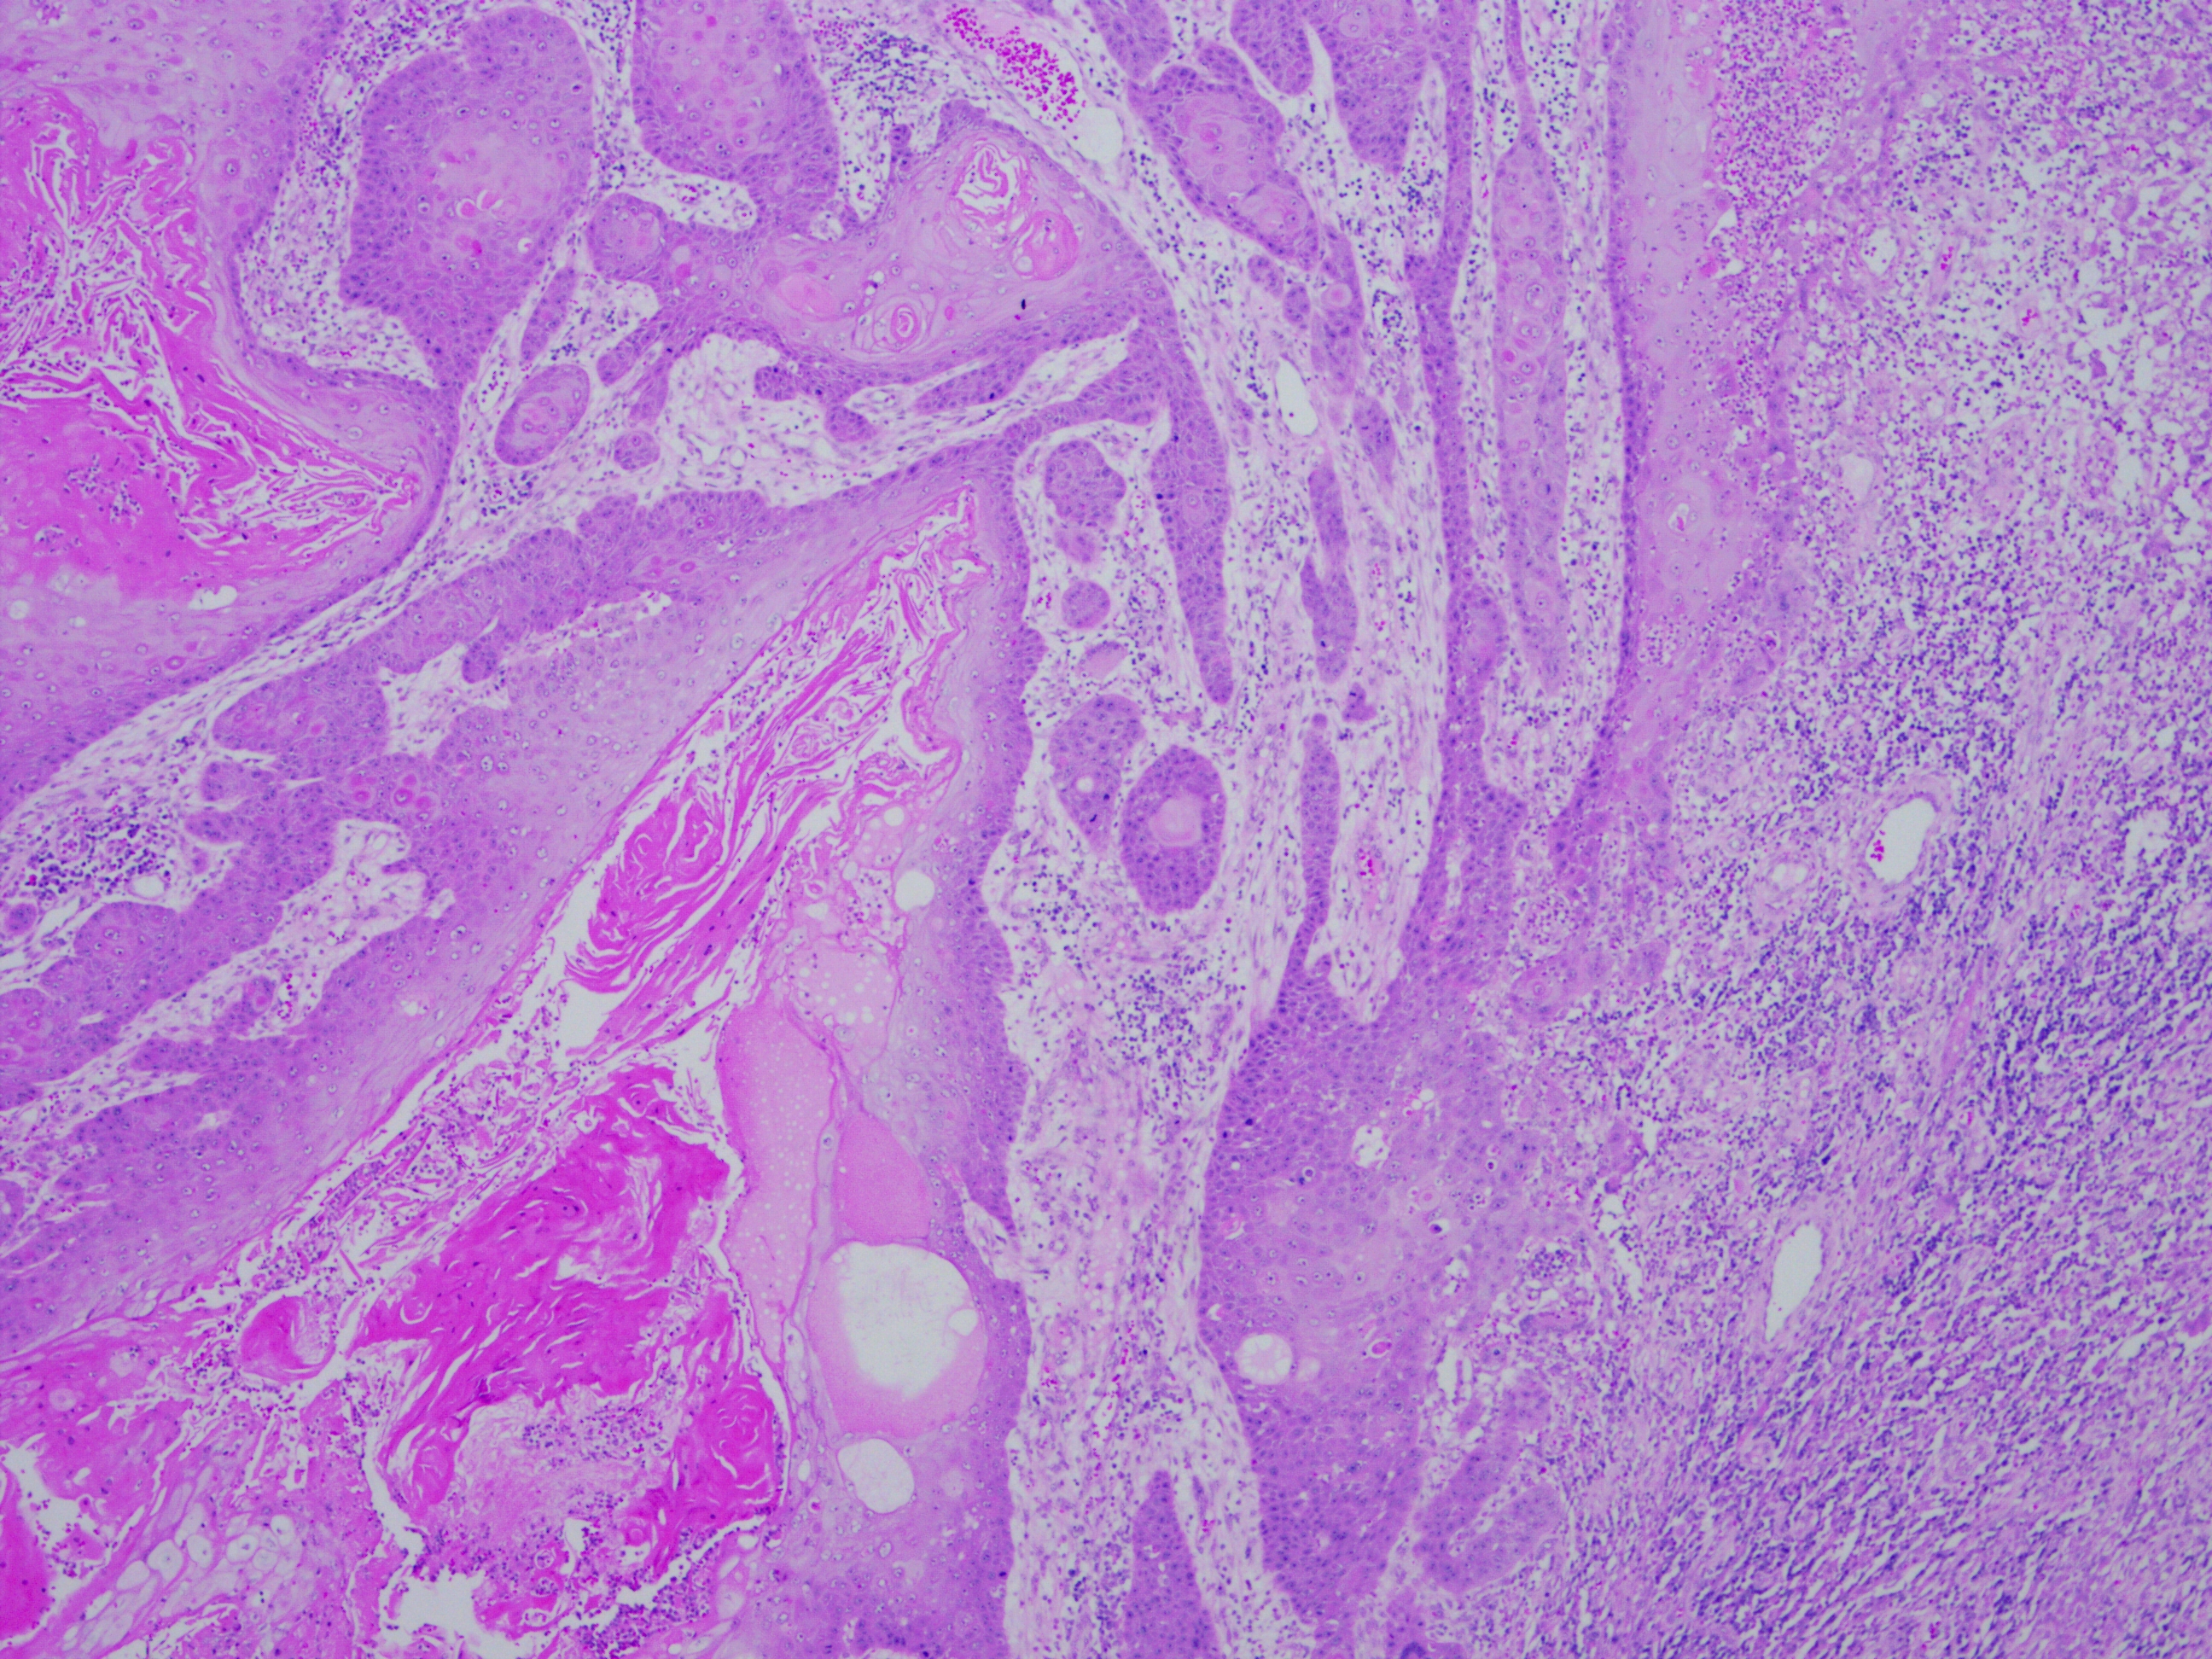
View 1: 4x objective.
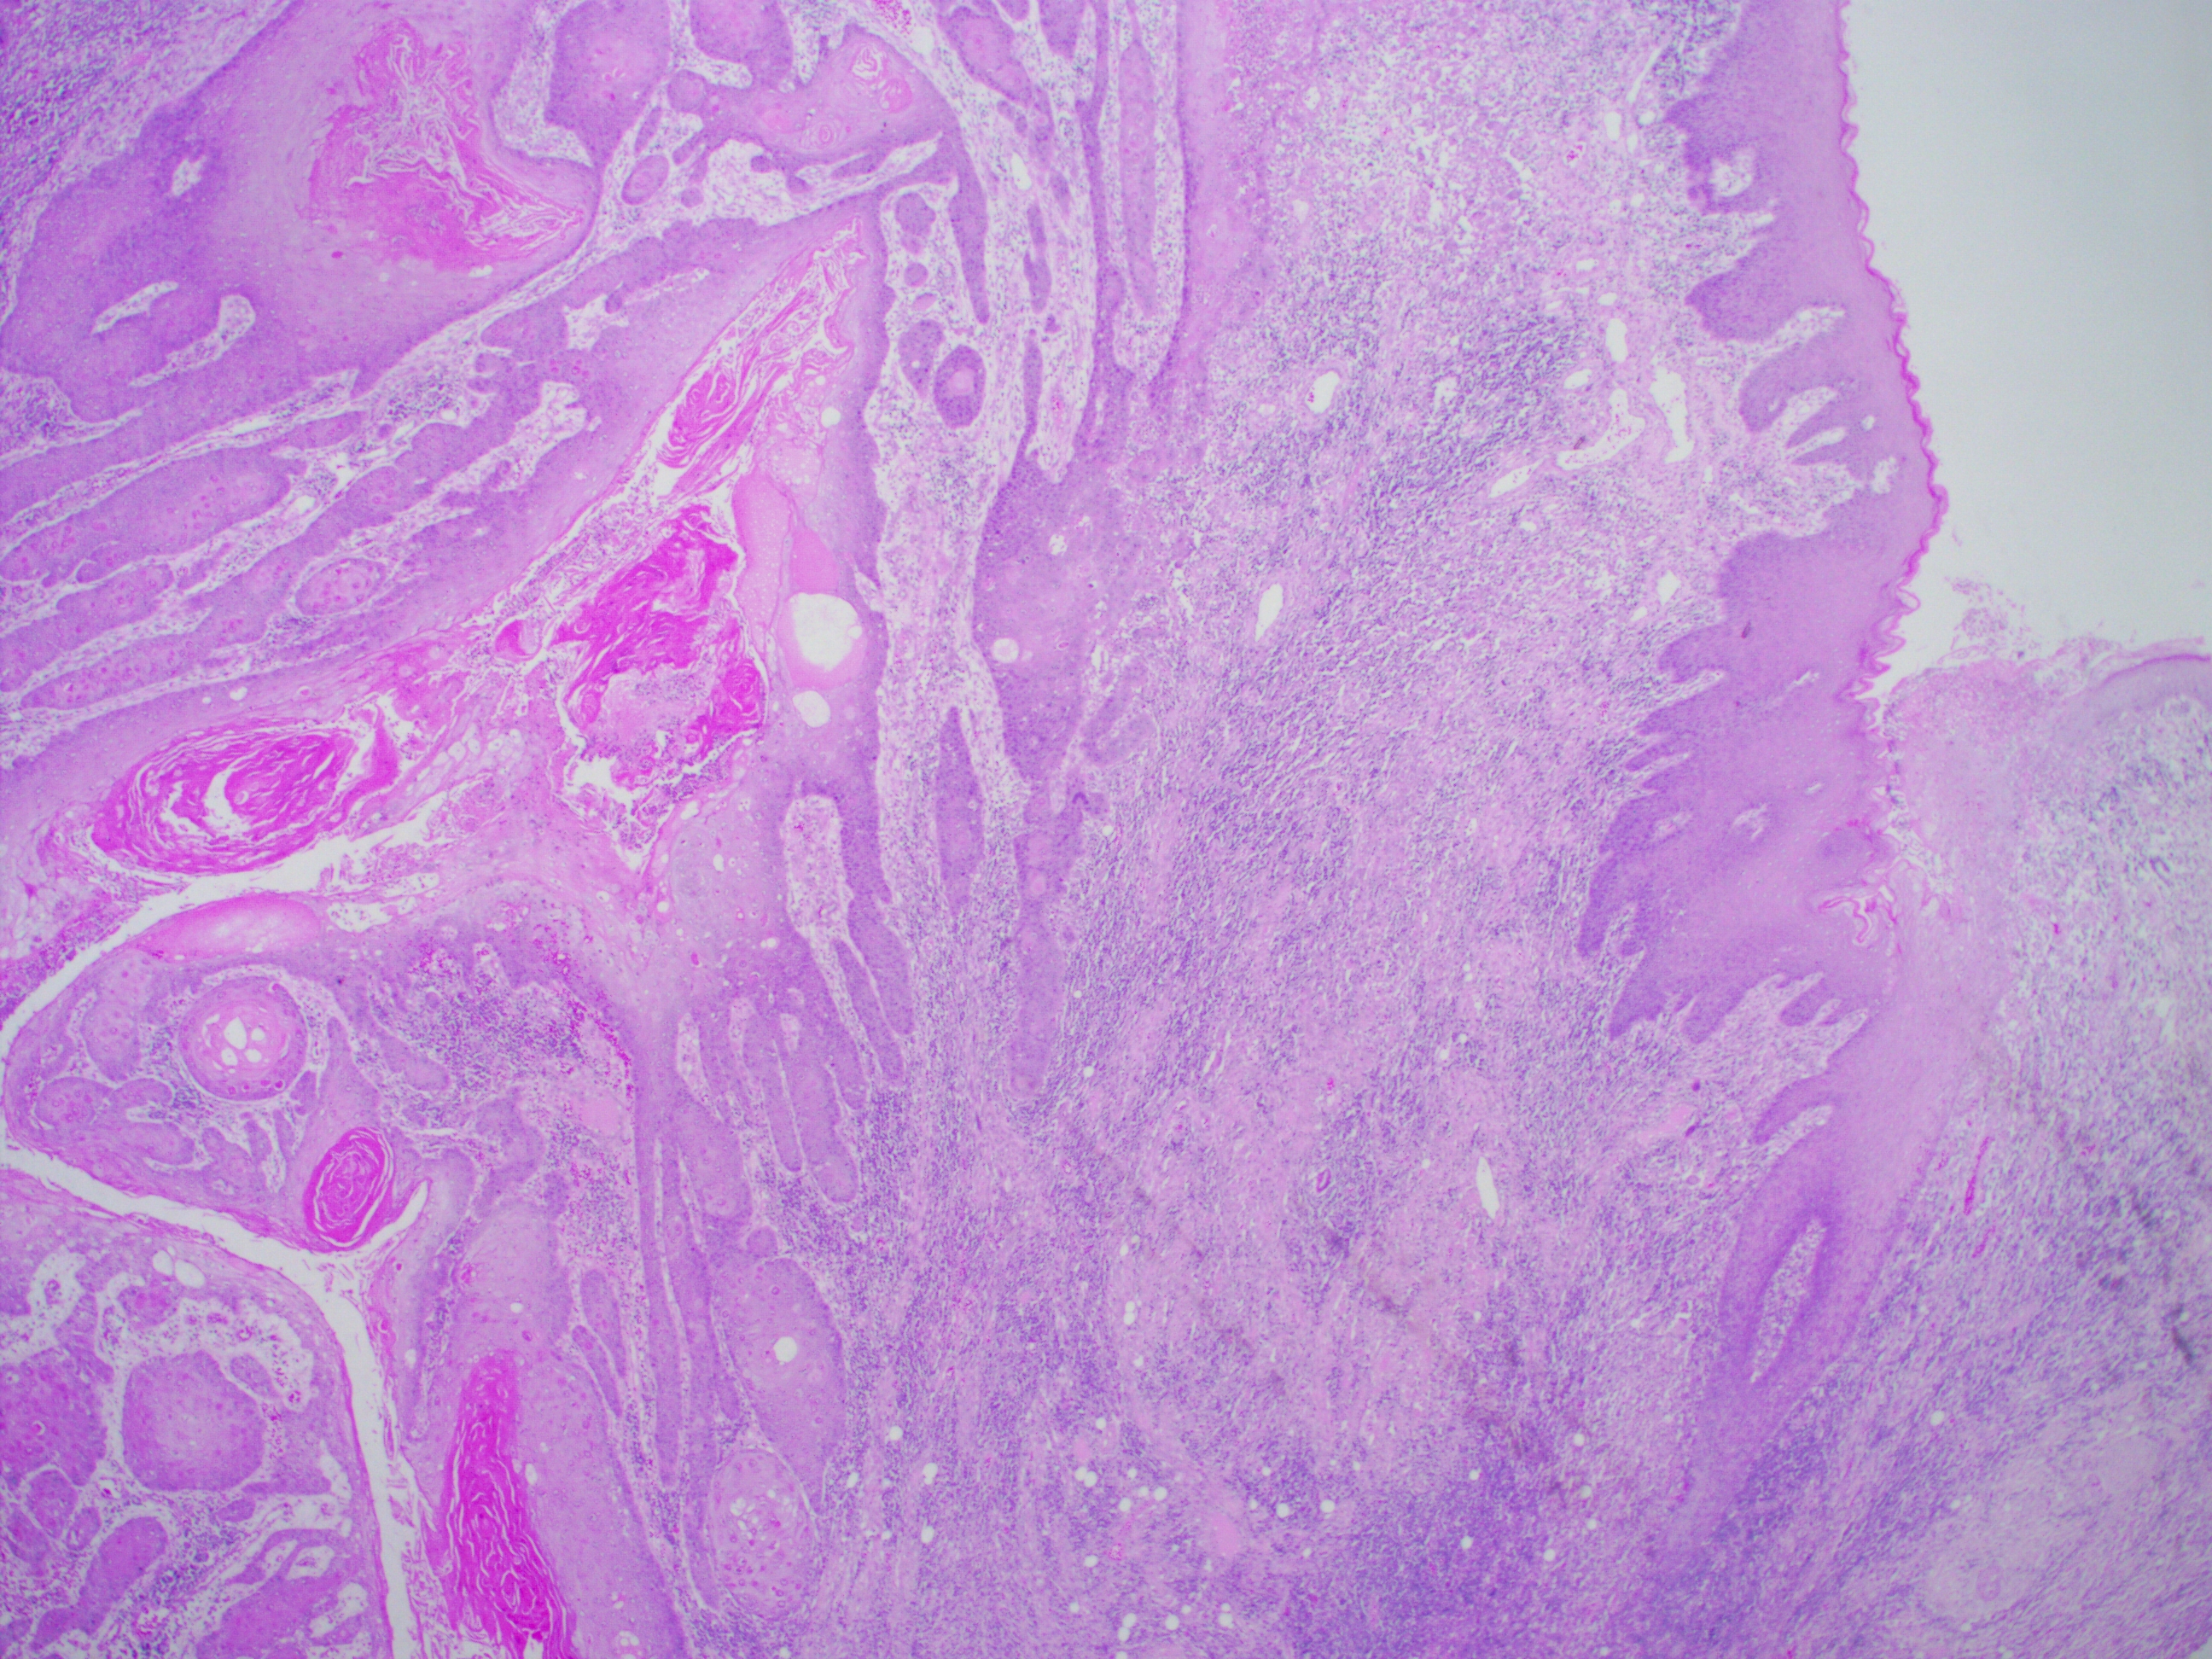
View 2: 2x objective.
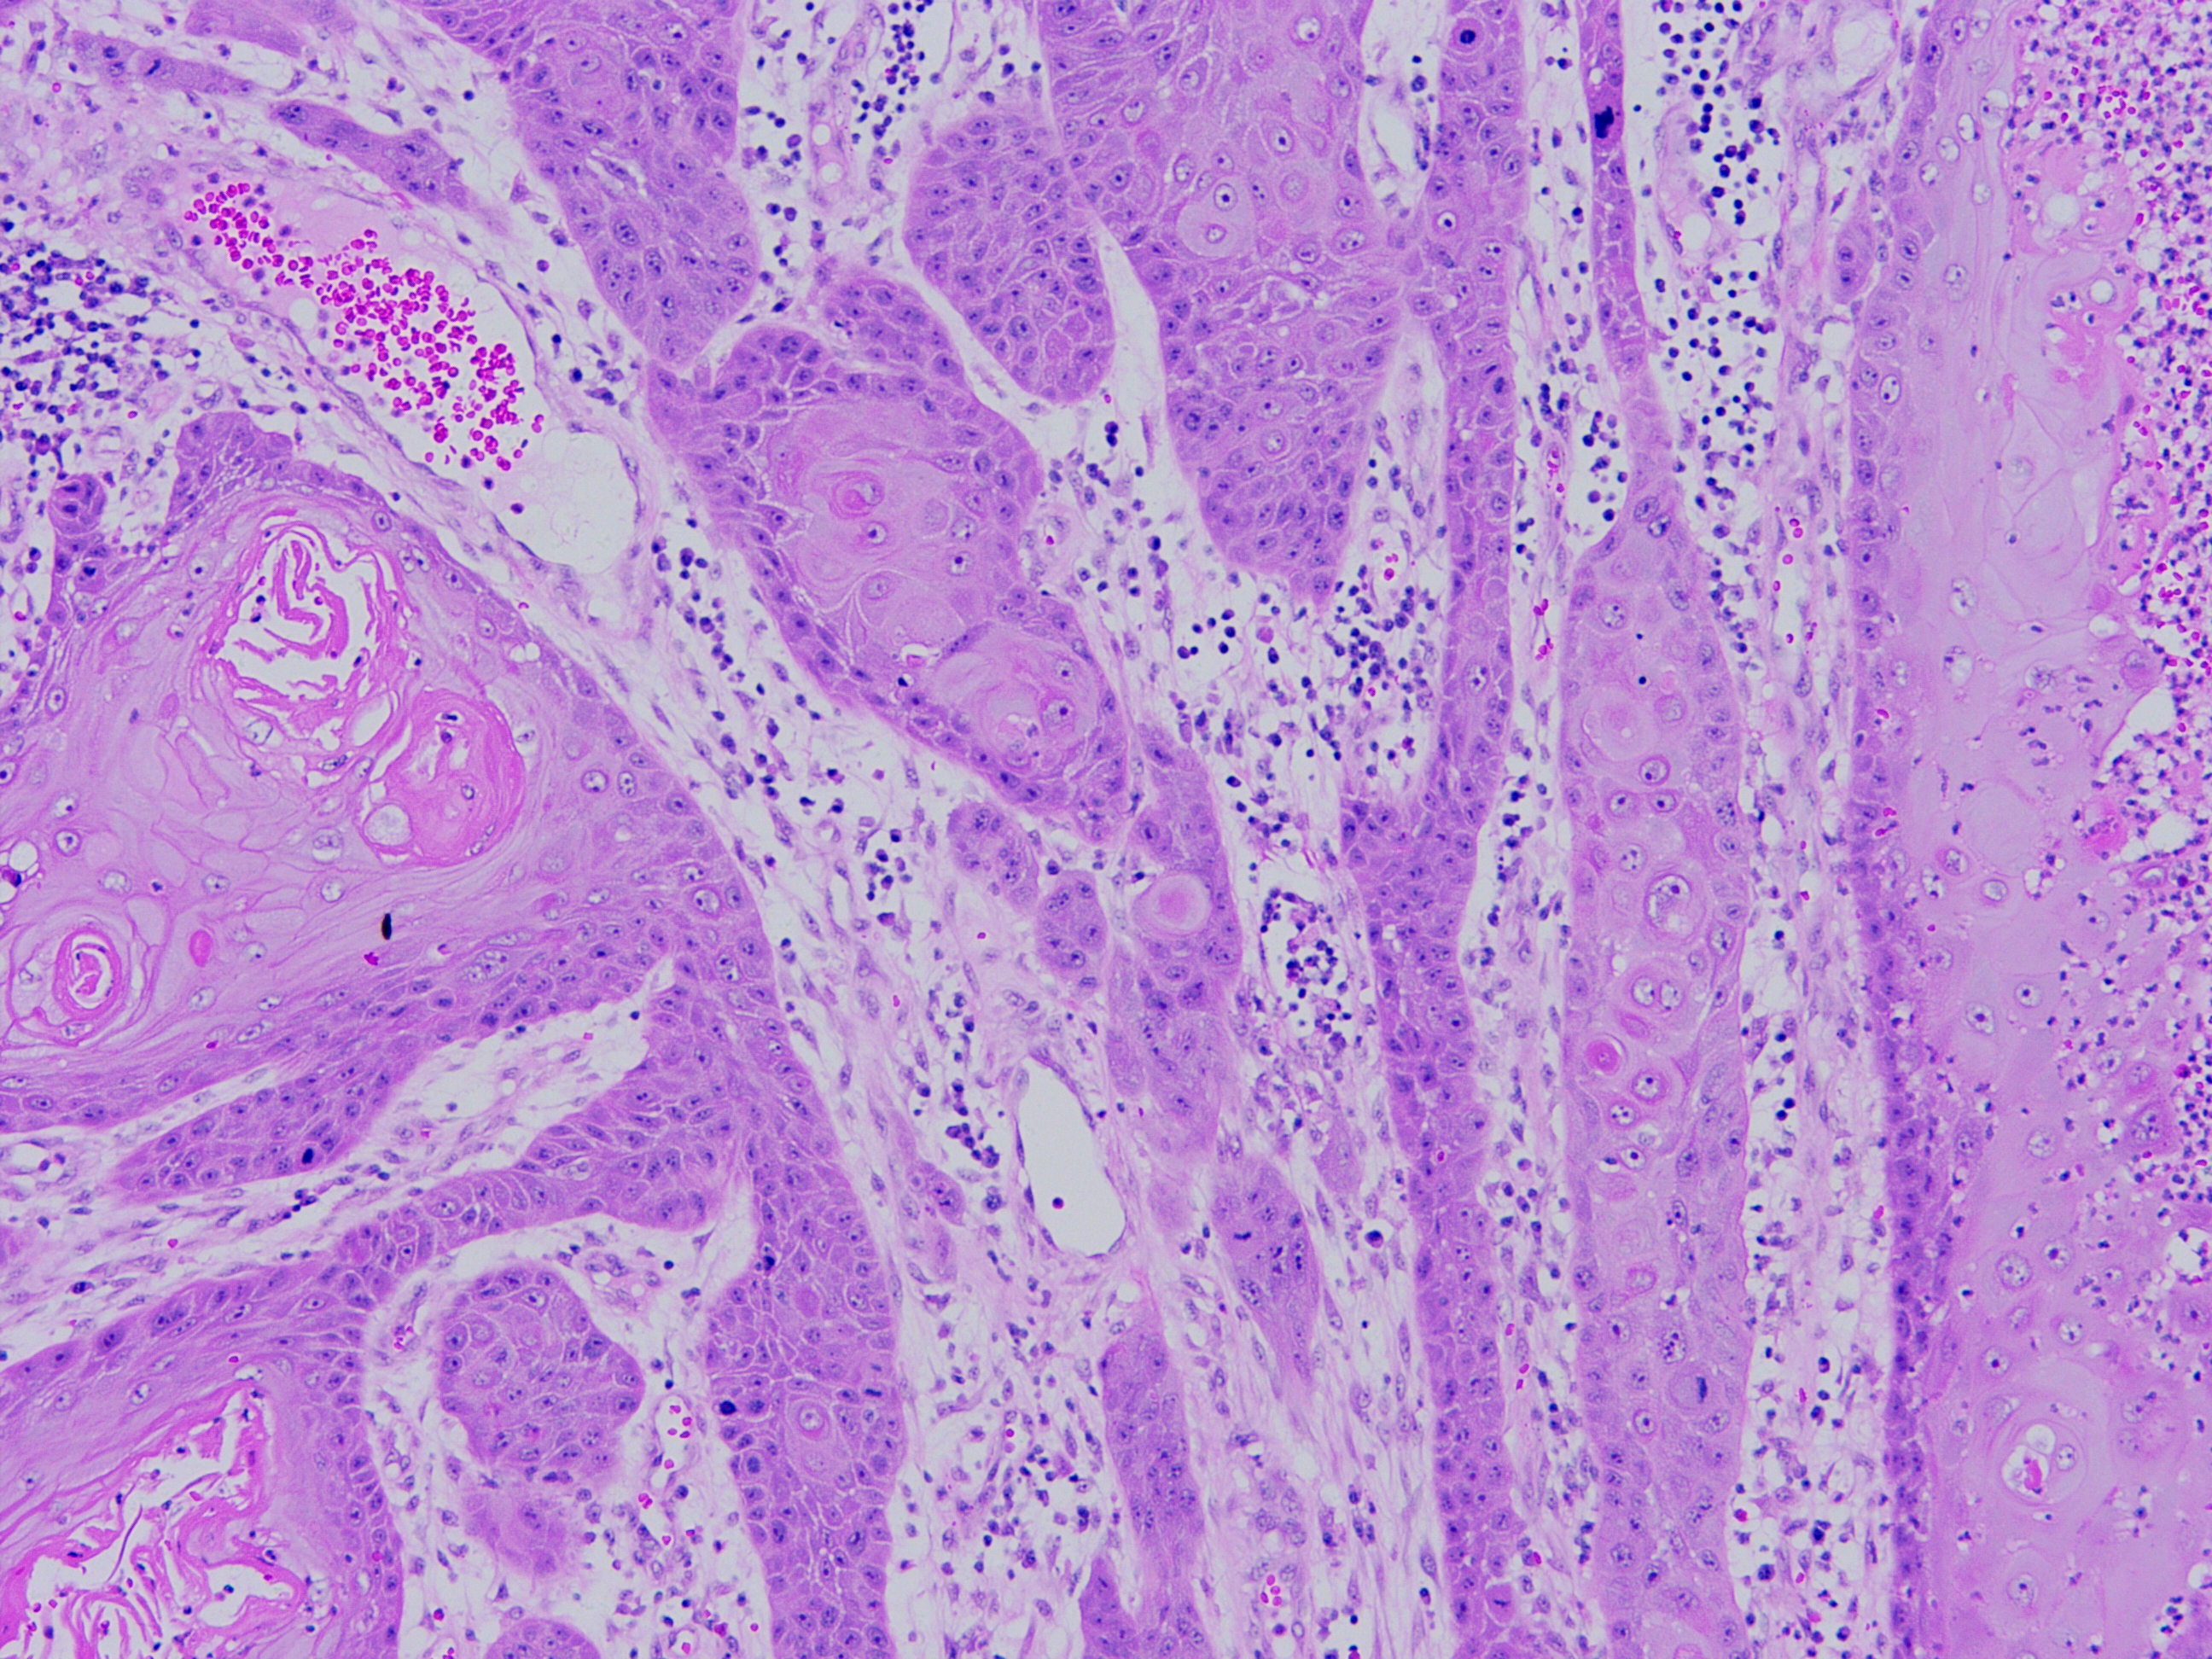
View 3: 10x objective.
Paraffin section from the tongue, H&E: three microscope photos from the tumor.
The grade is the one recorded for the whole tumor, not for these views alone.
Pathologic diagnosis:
Moderately differentiated oral squamous cell carcinoma.